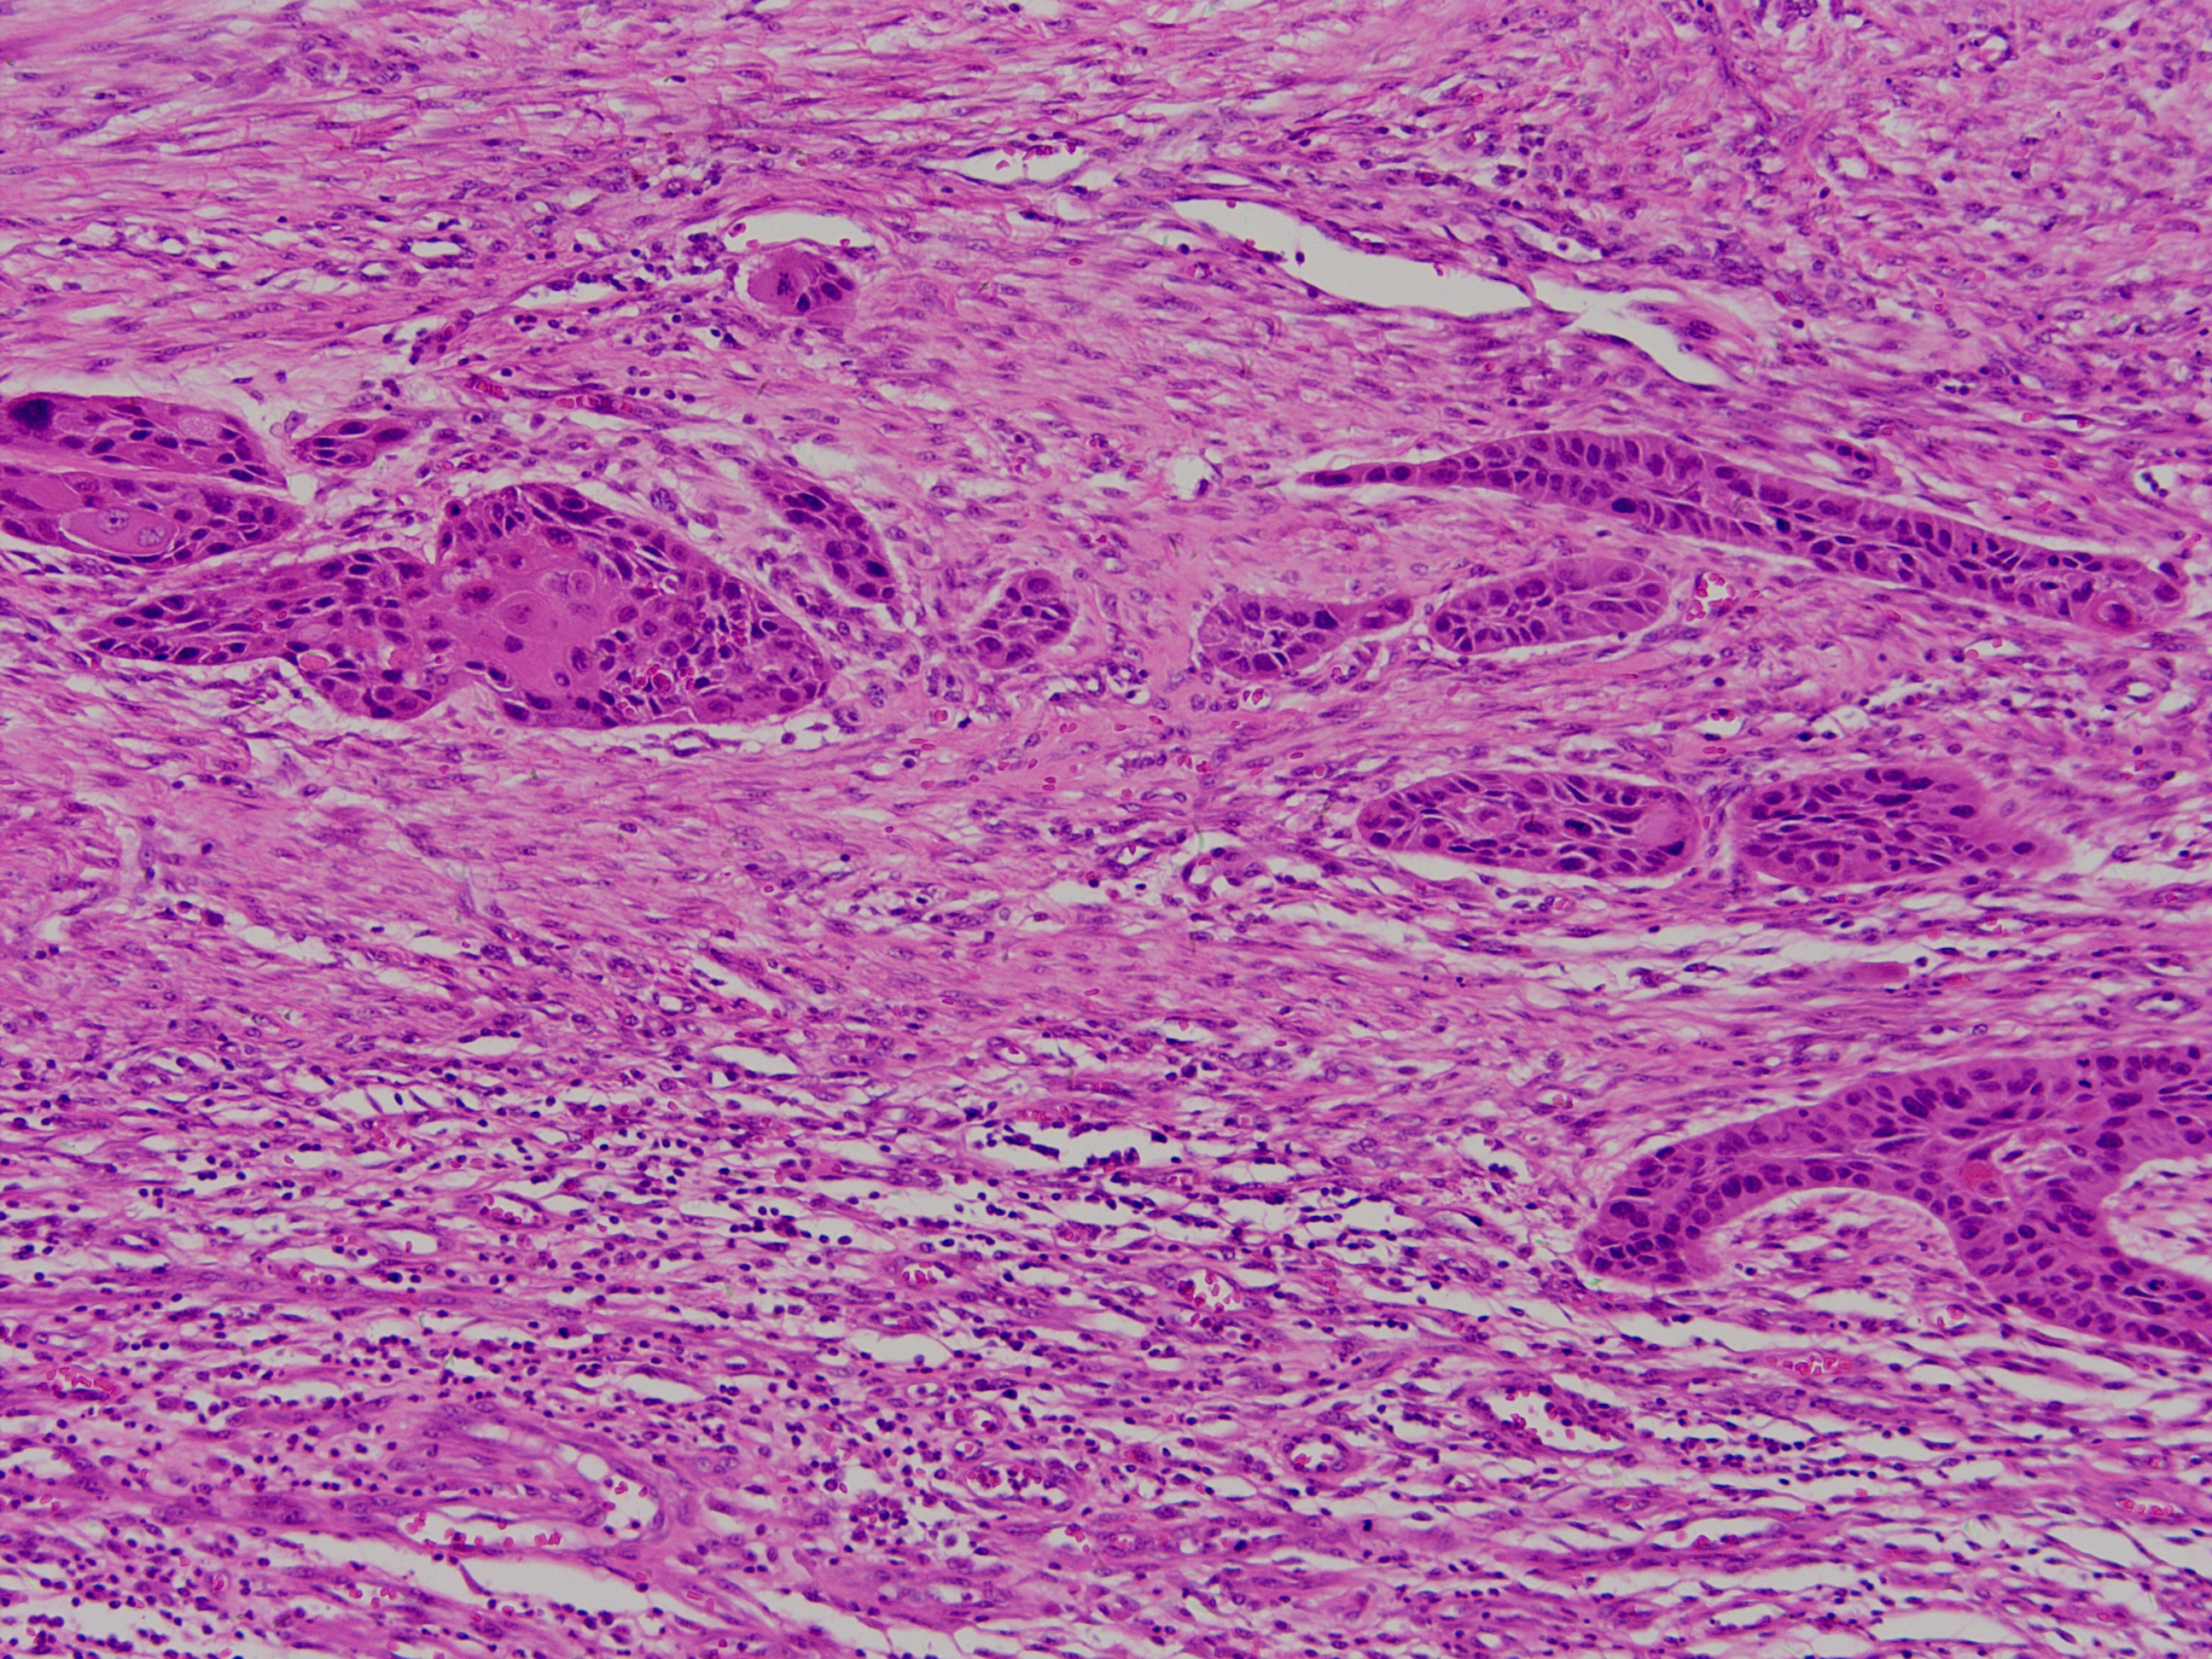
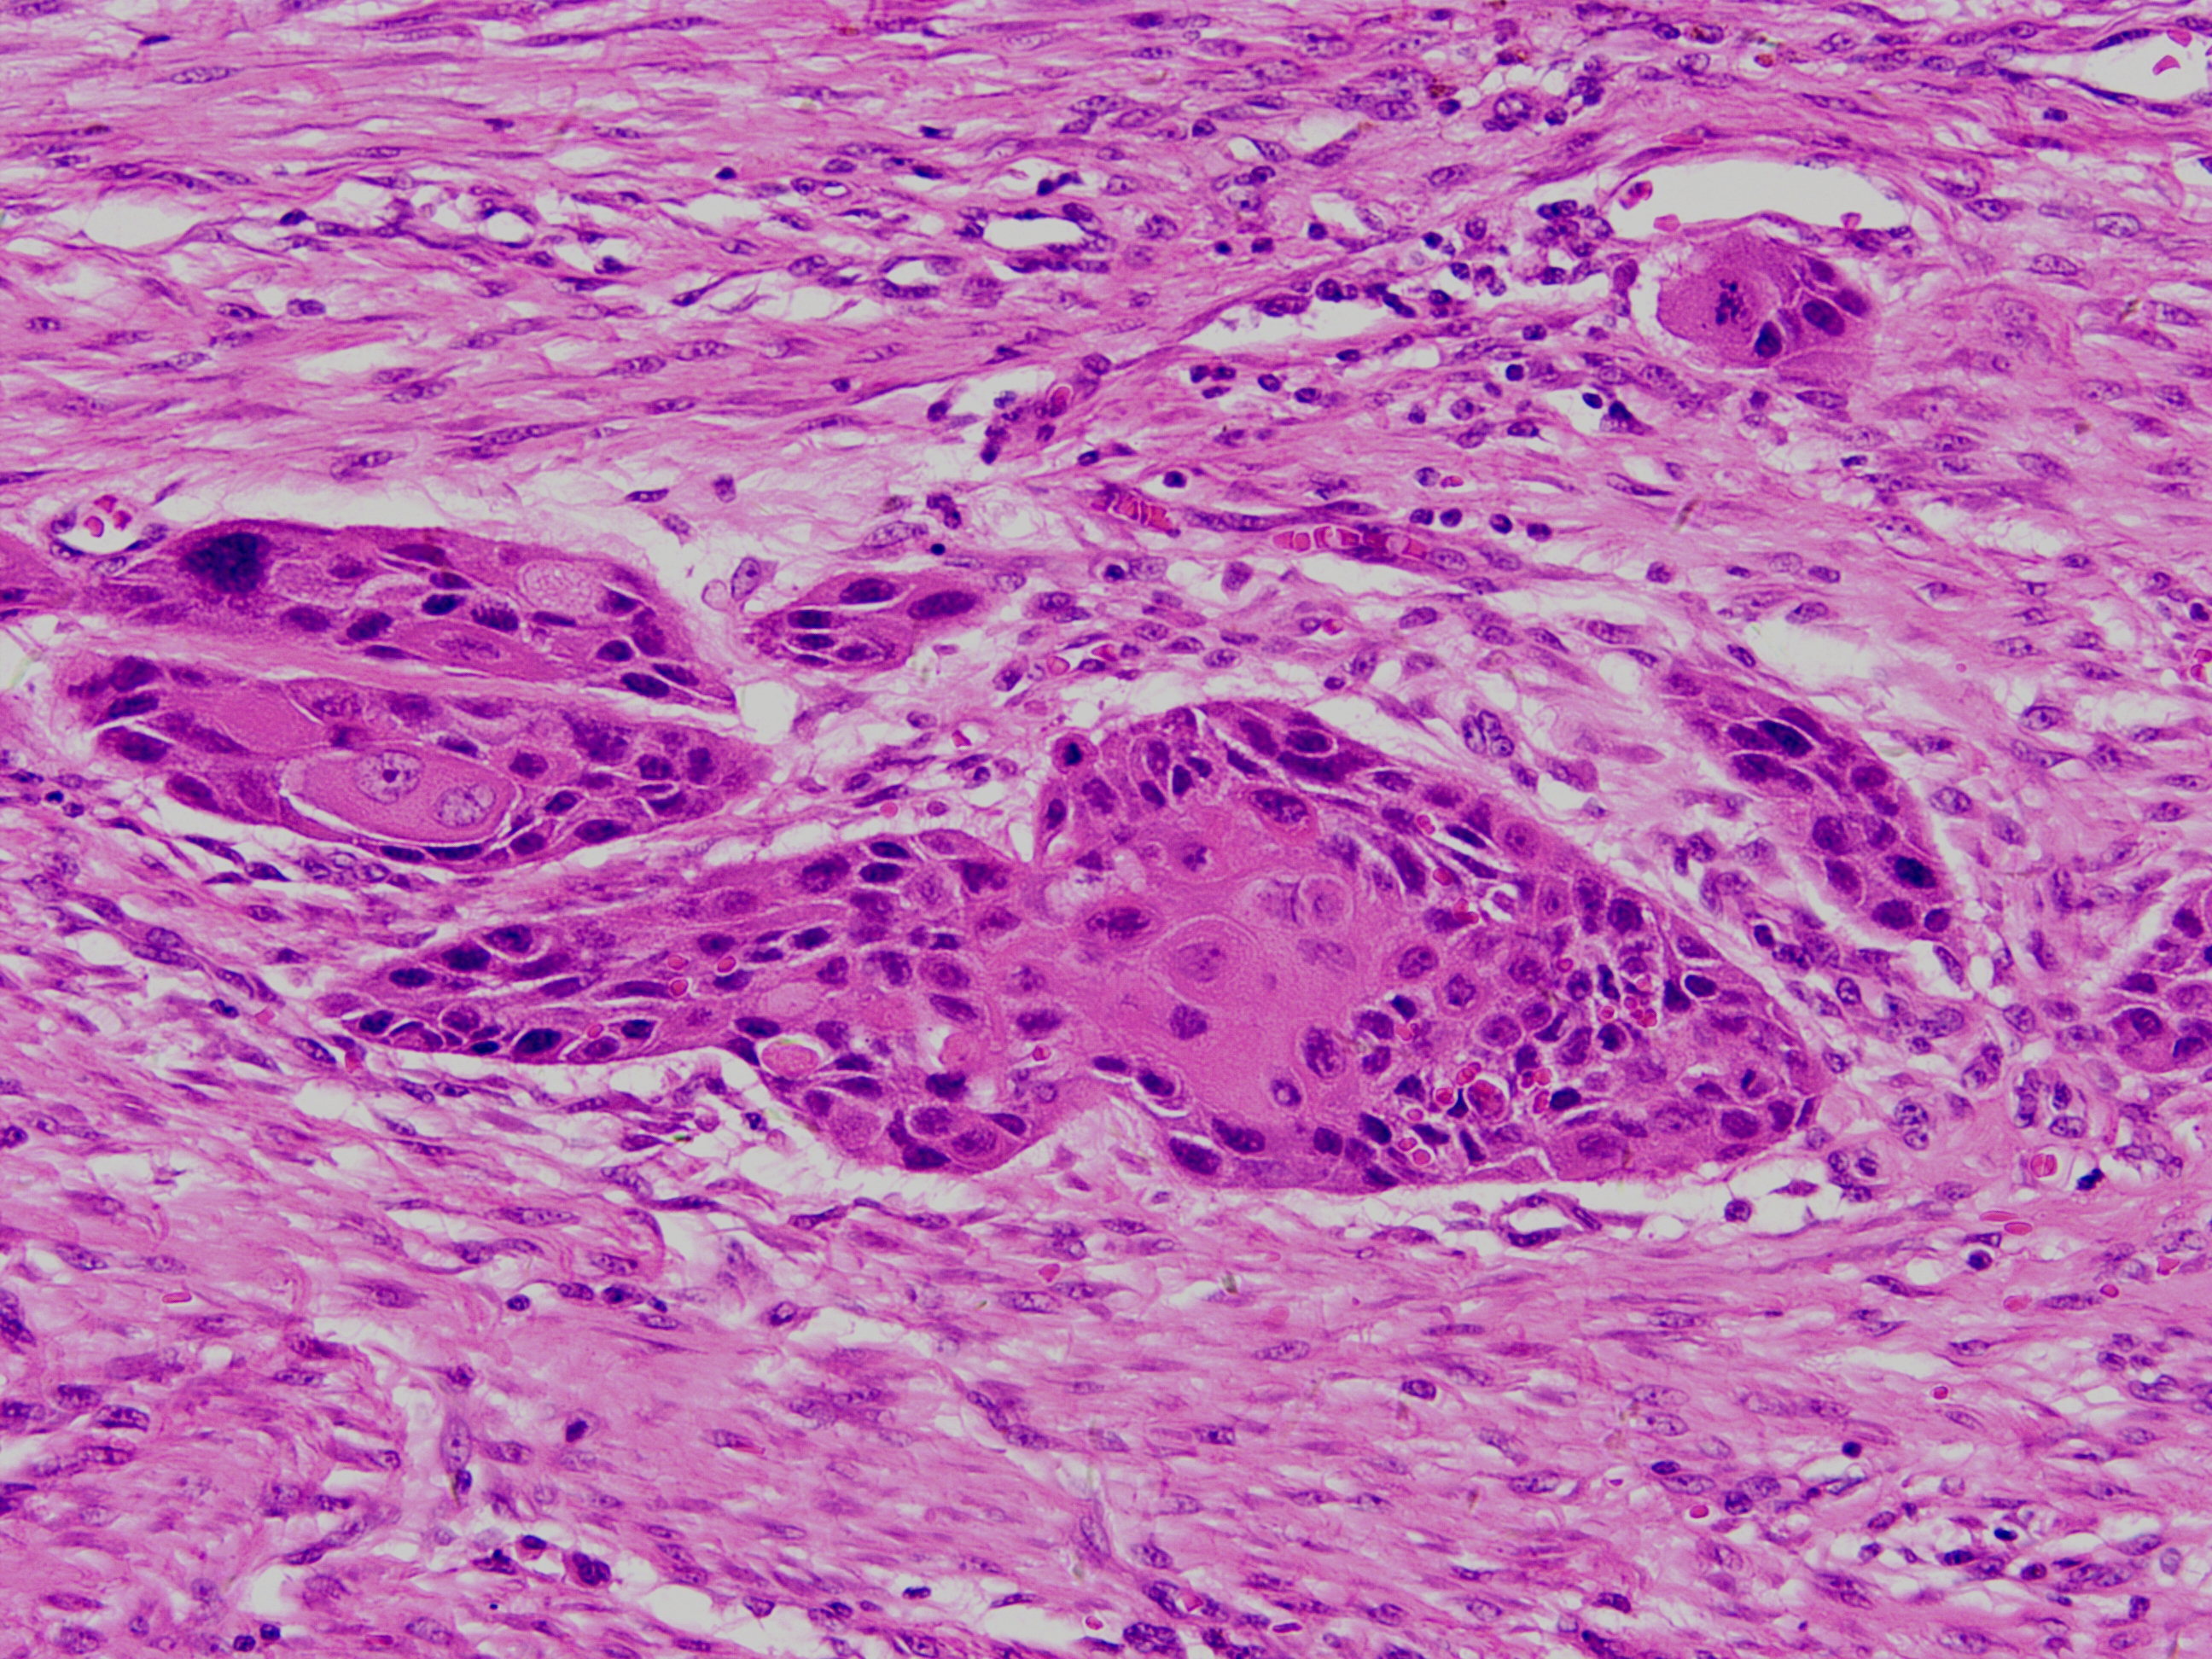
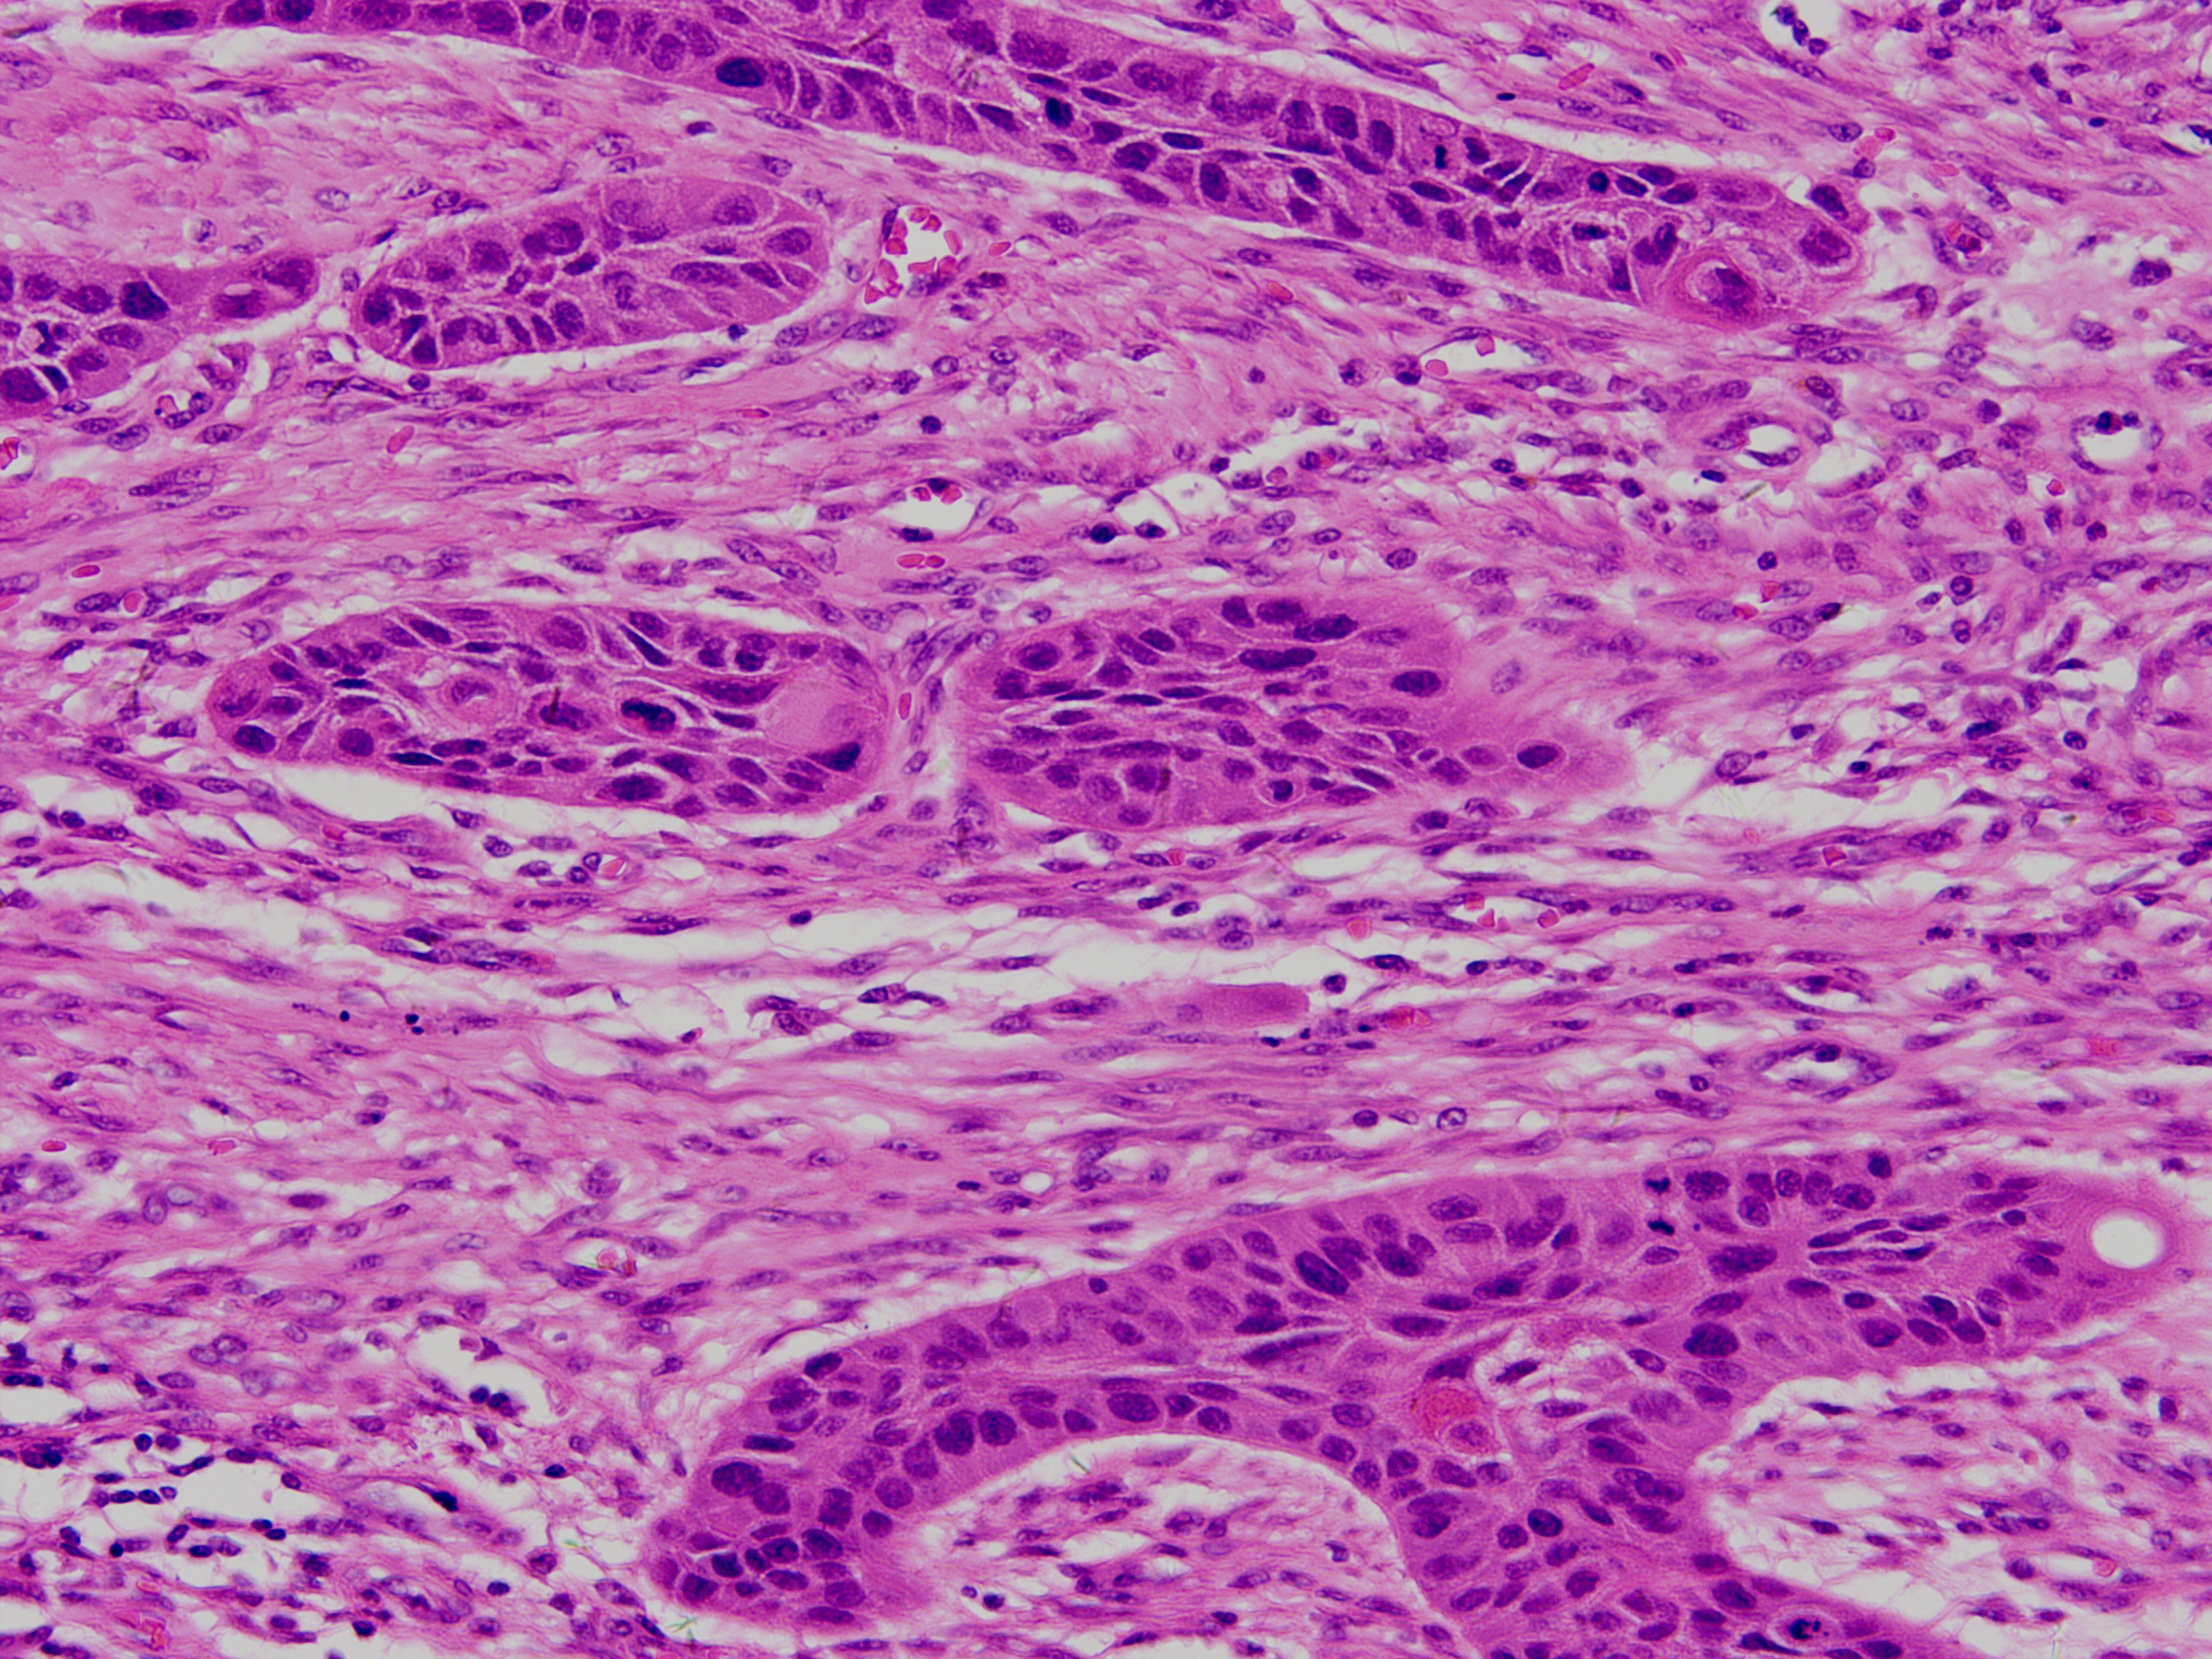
Histology of a lesion of the tongue (H&E). The pathologist photographed the core of the tumor.
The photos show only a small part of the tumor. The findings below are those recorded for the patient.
{
  "diagnosis": "oral squamous cell carcinoma",
  "differentiation": "moderately differentiated",
  "recorded_in_chart": {
    "vascular_invasion": false,
    "perineural_invasion": false,
    "lymph_node_metastasis": false,
    "surgical_margin": "clear of tumor"
  }
}